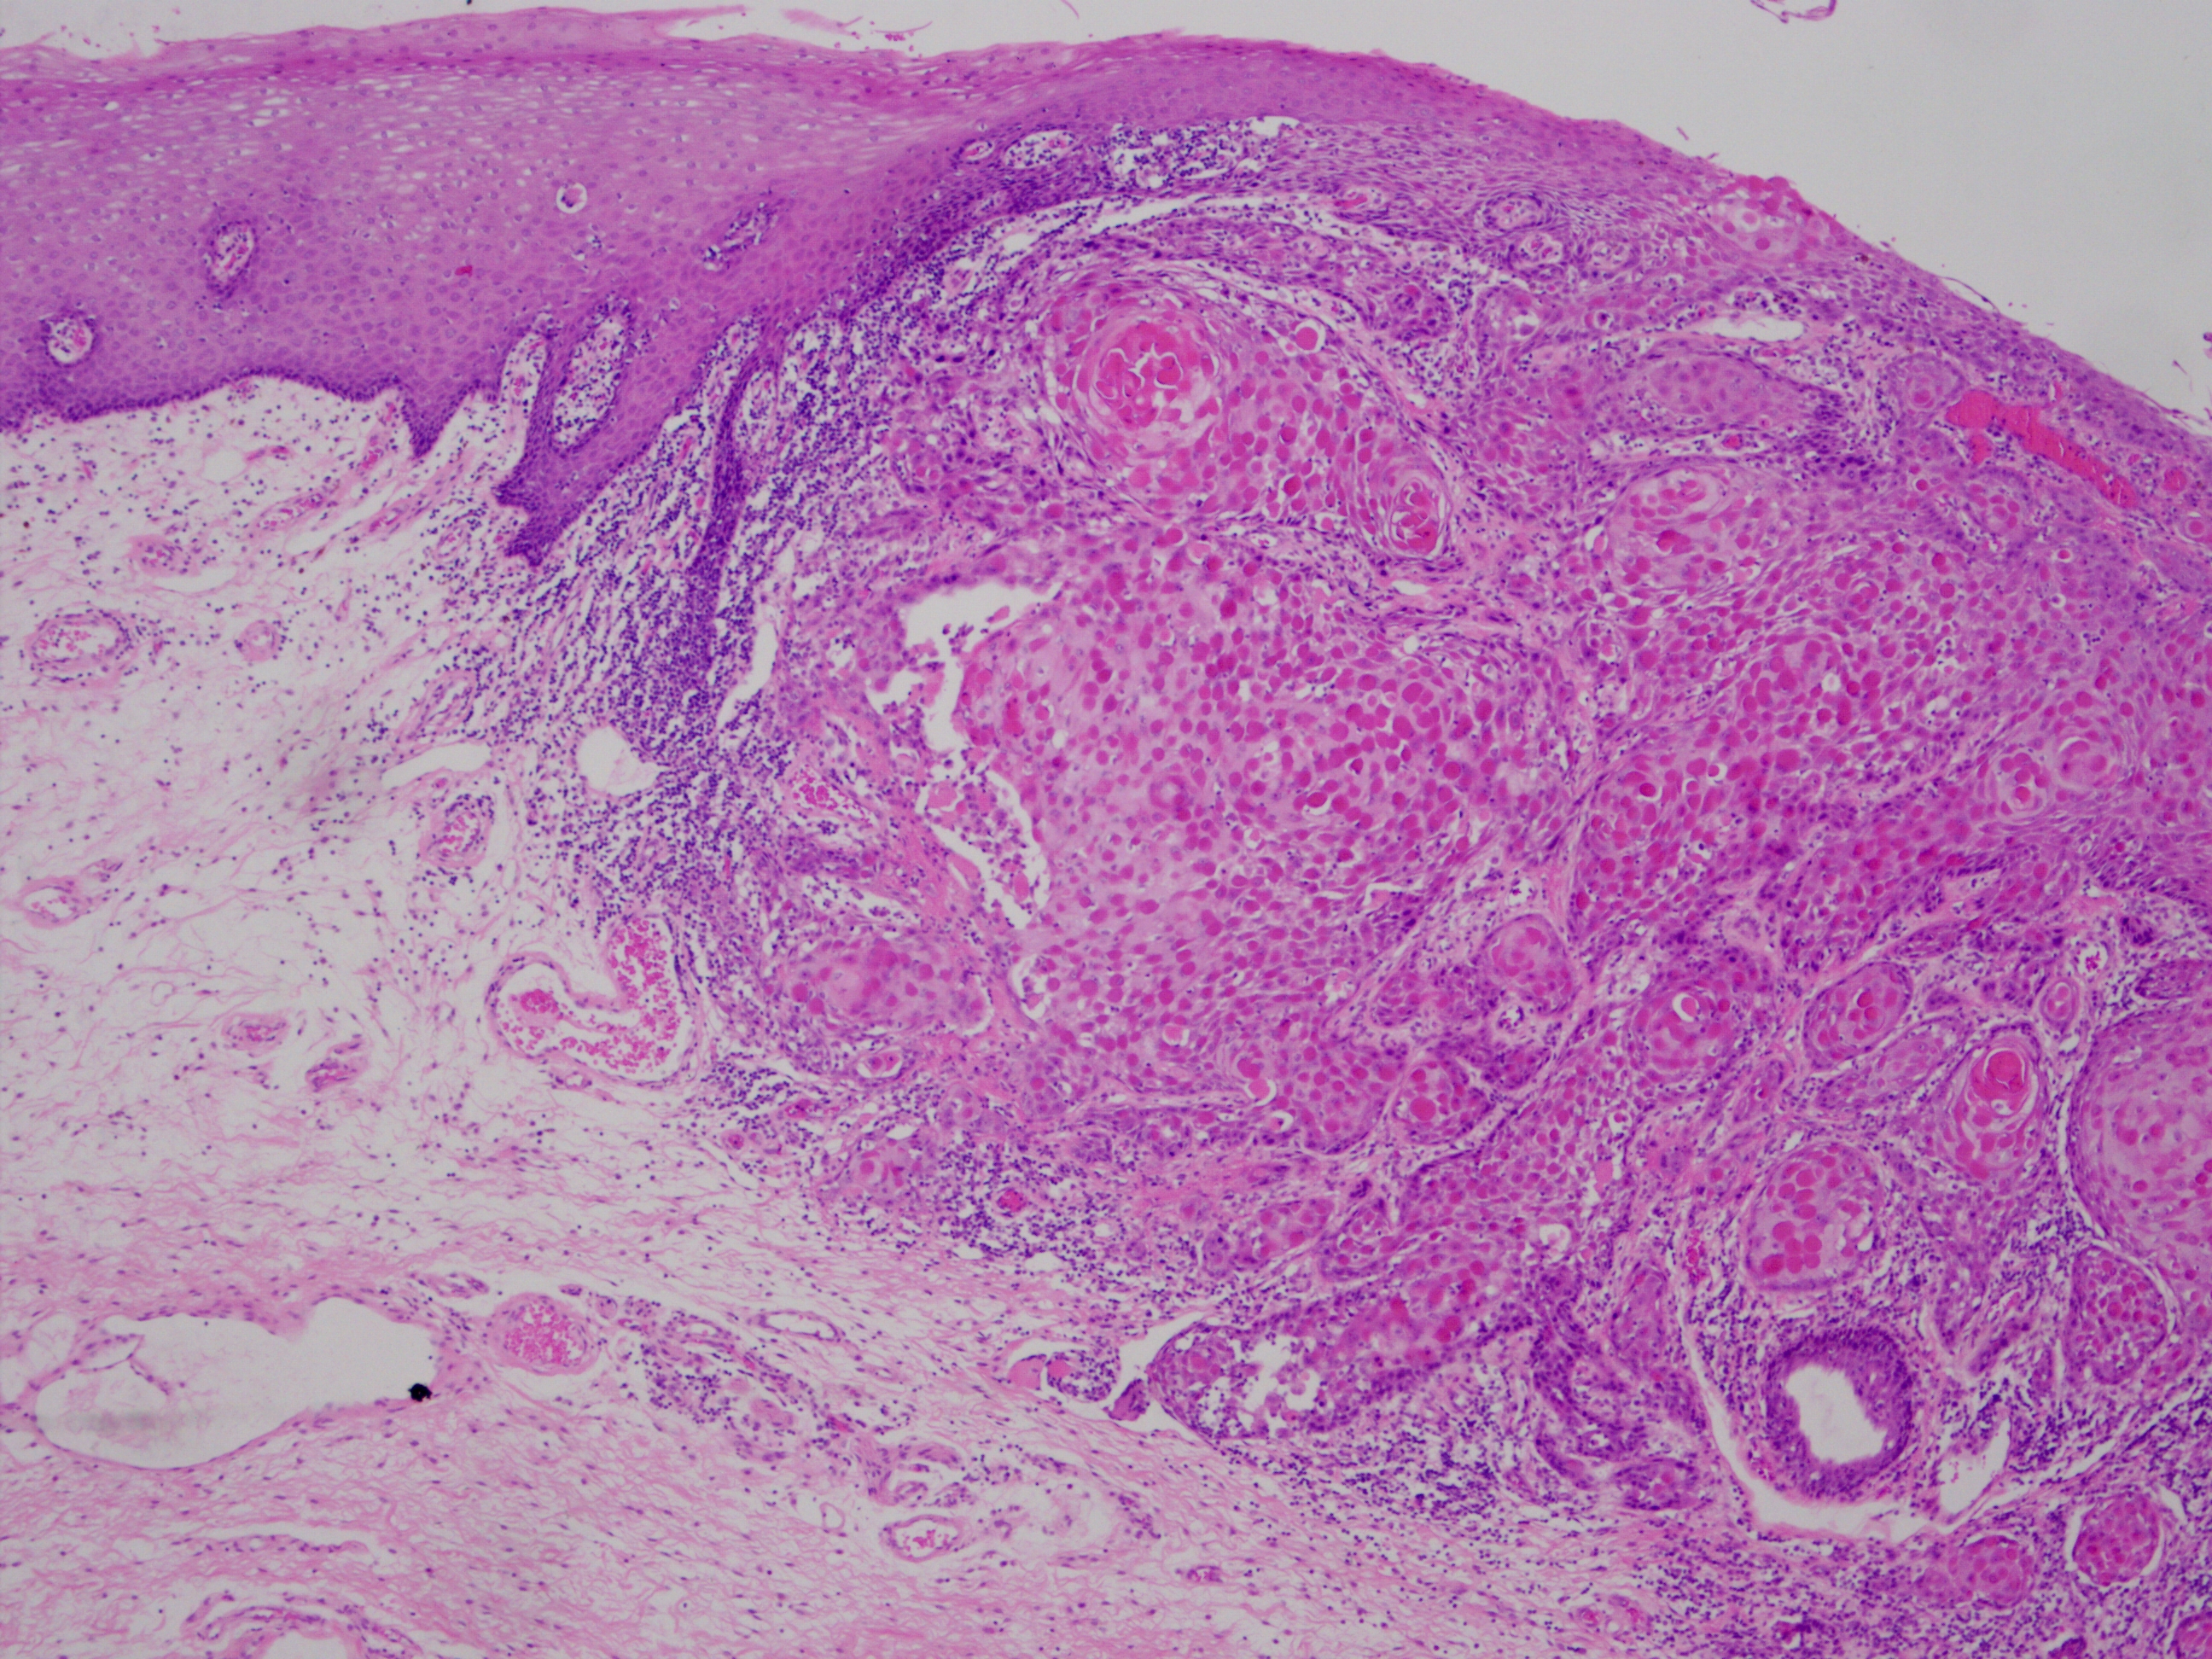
Above: total magnification 40×.
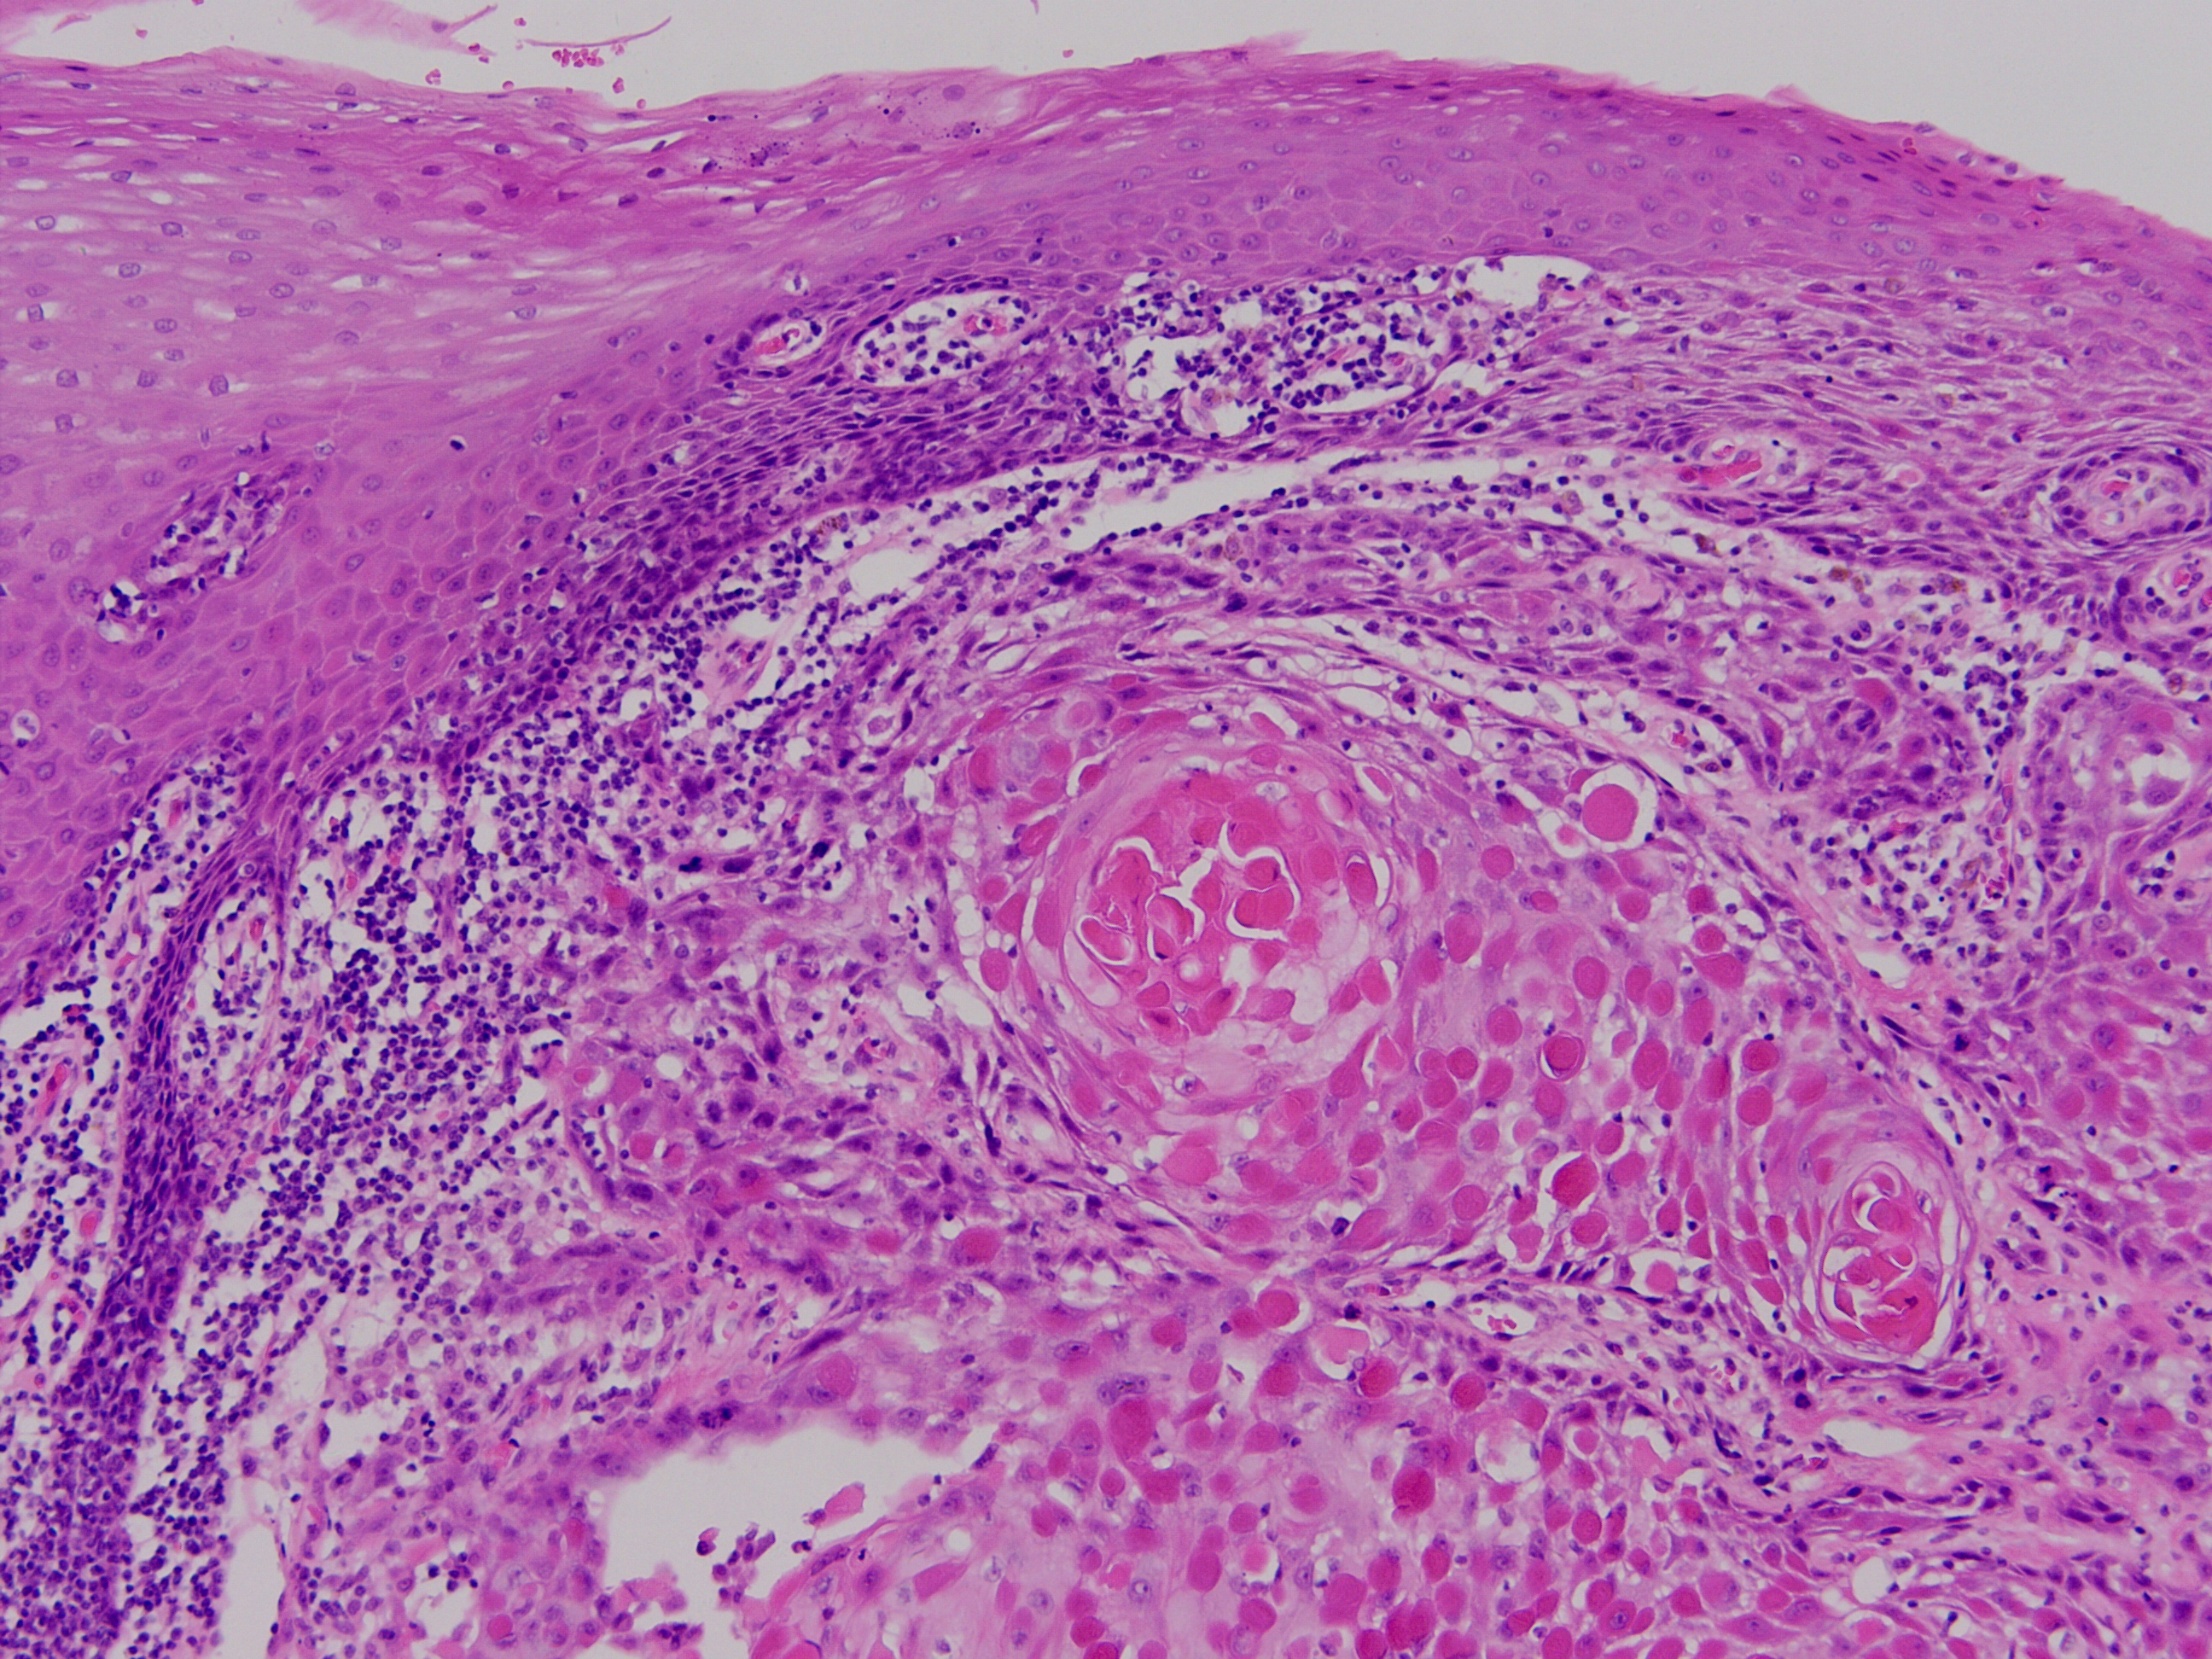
Above: total magnification 100×.
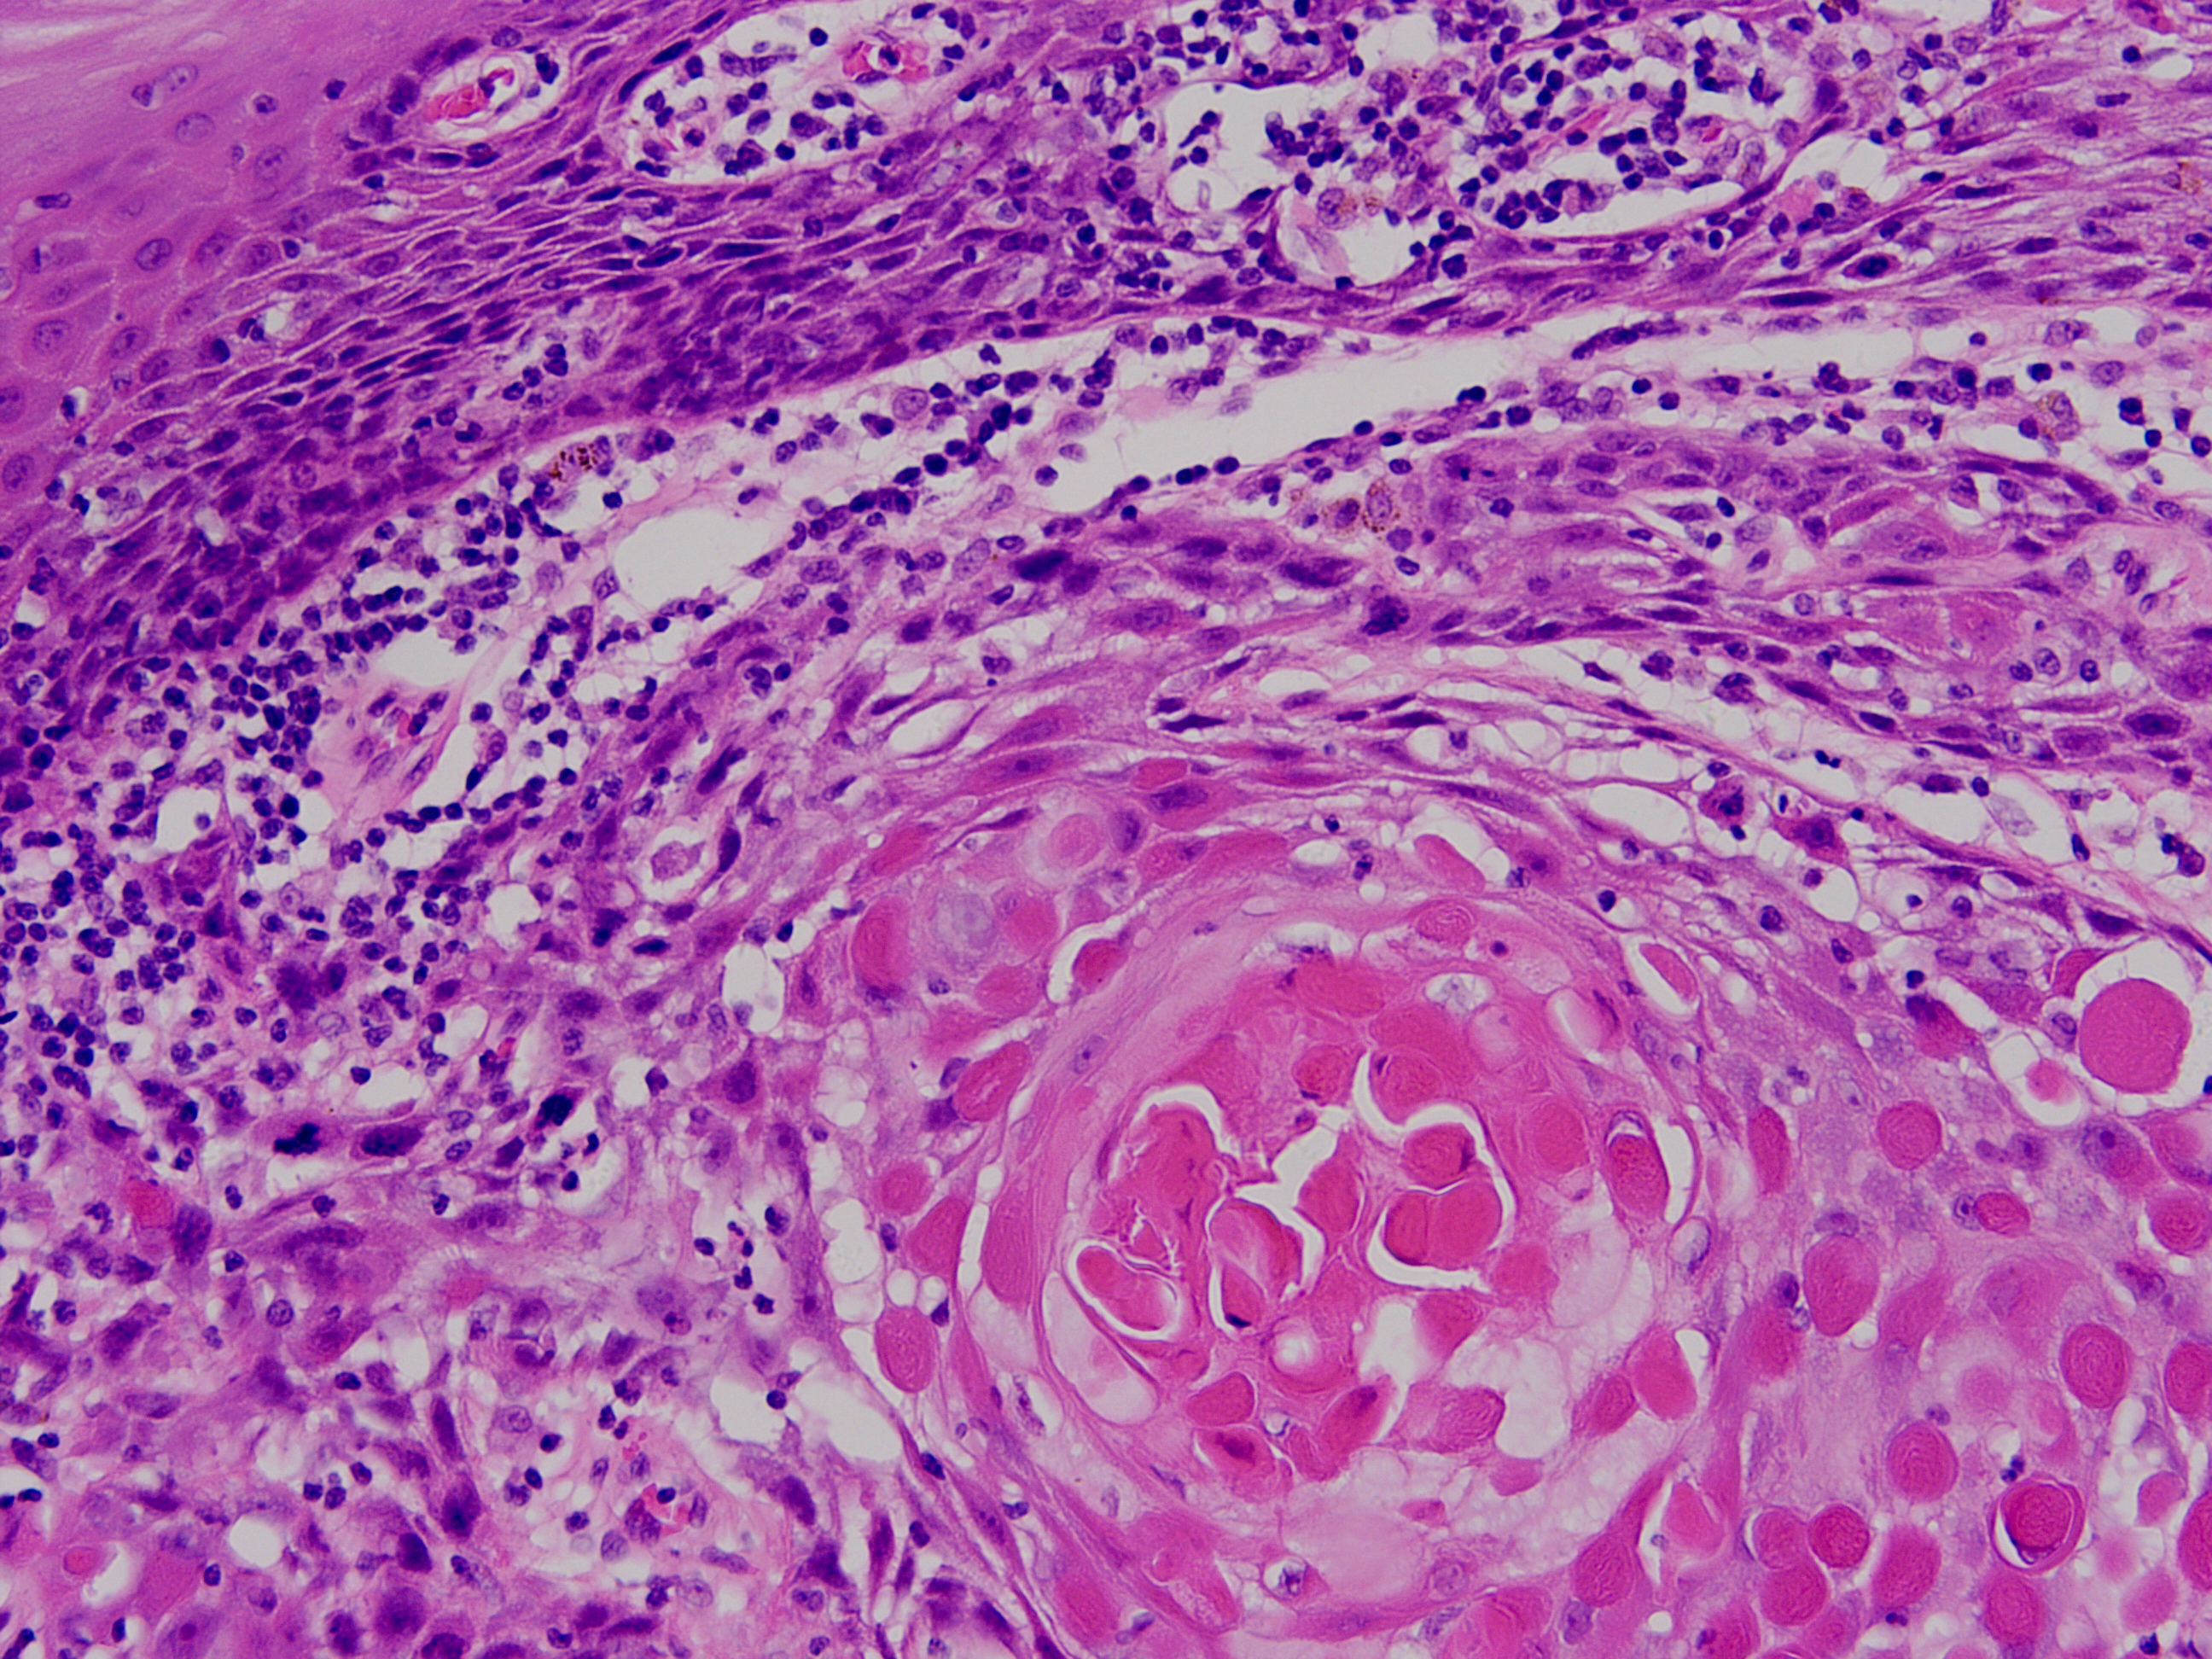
Above: total magnification 200×.
H&E section from the gingiva or jaw showing the tumor.
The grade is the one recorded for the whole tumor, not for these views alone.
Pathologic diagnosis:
Oral squamous cell carcinoma, well differentiated.